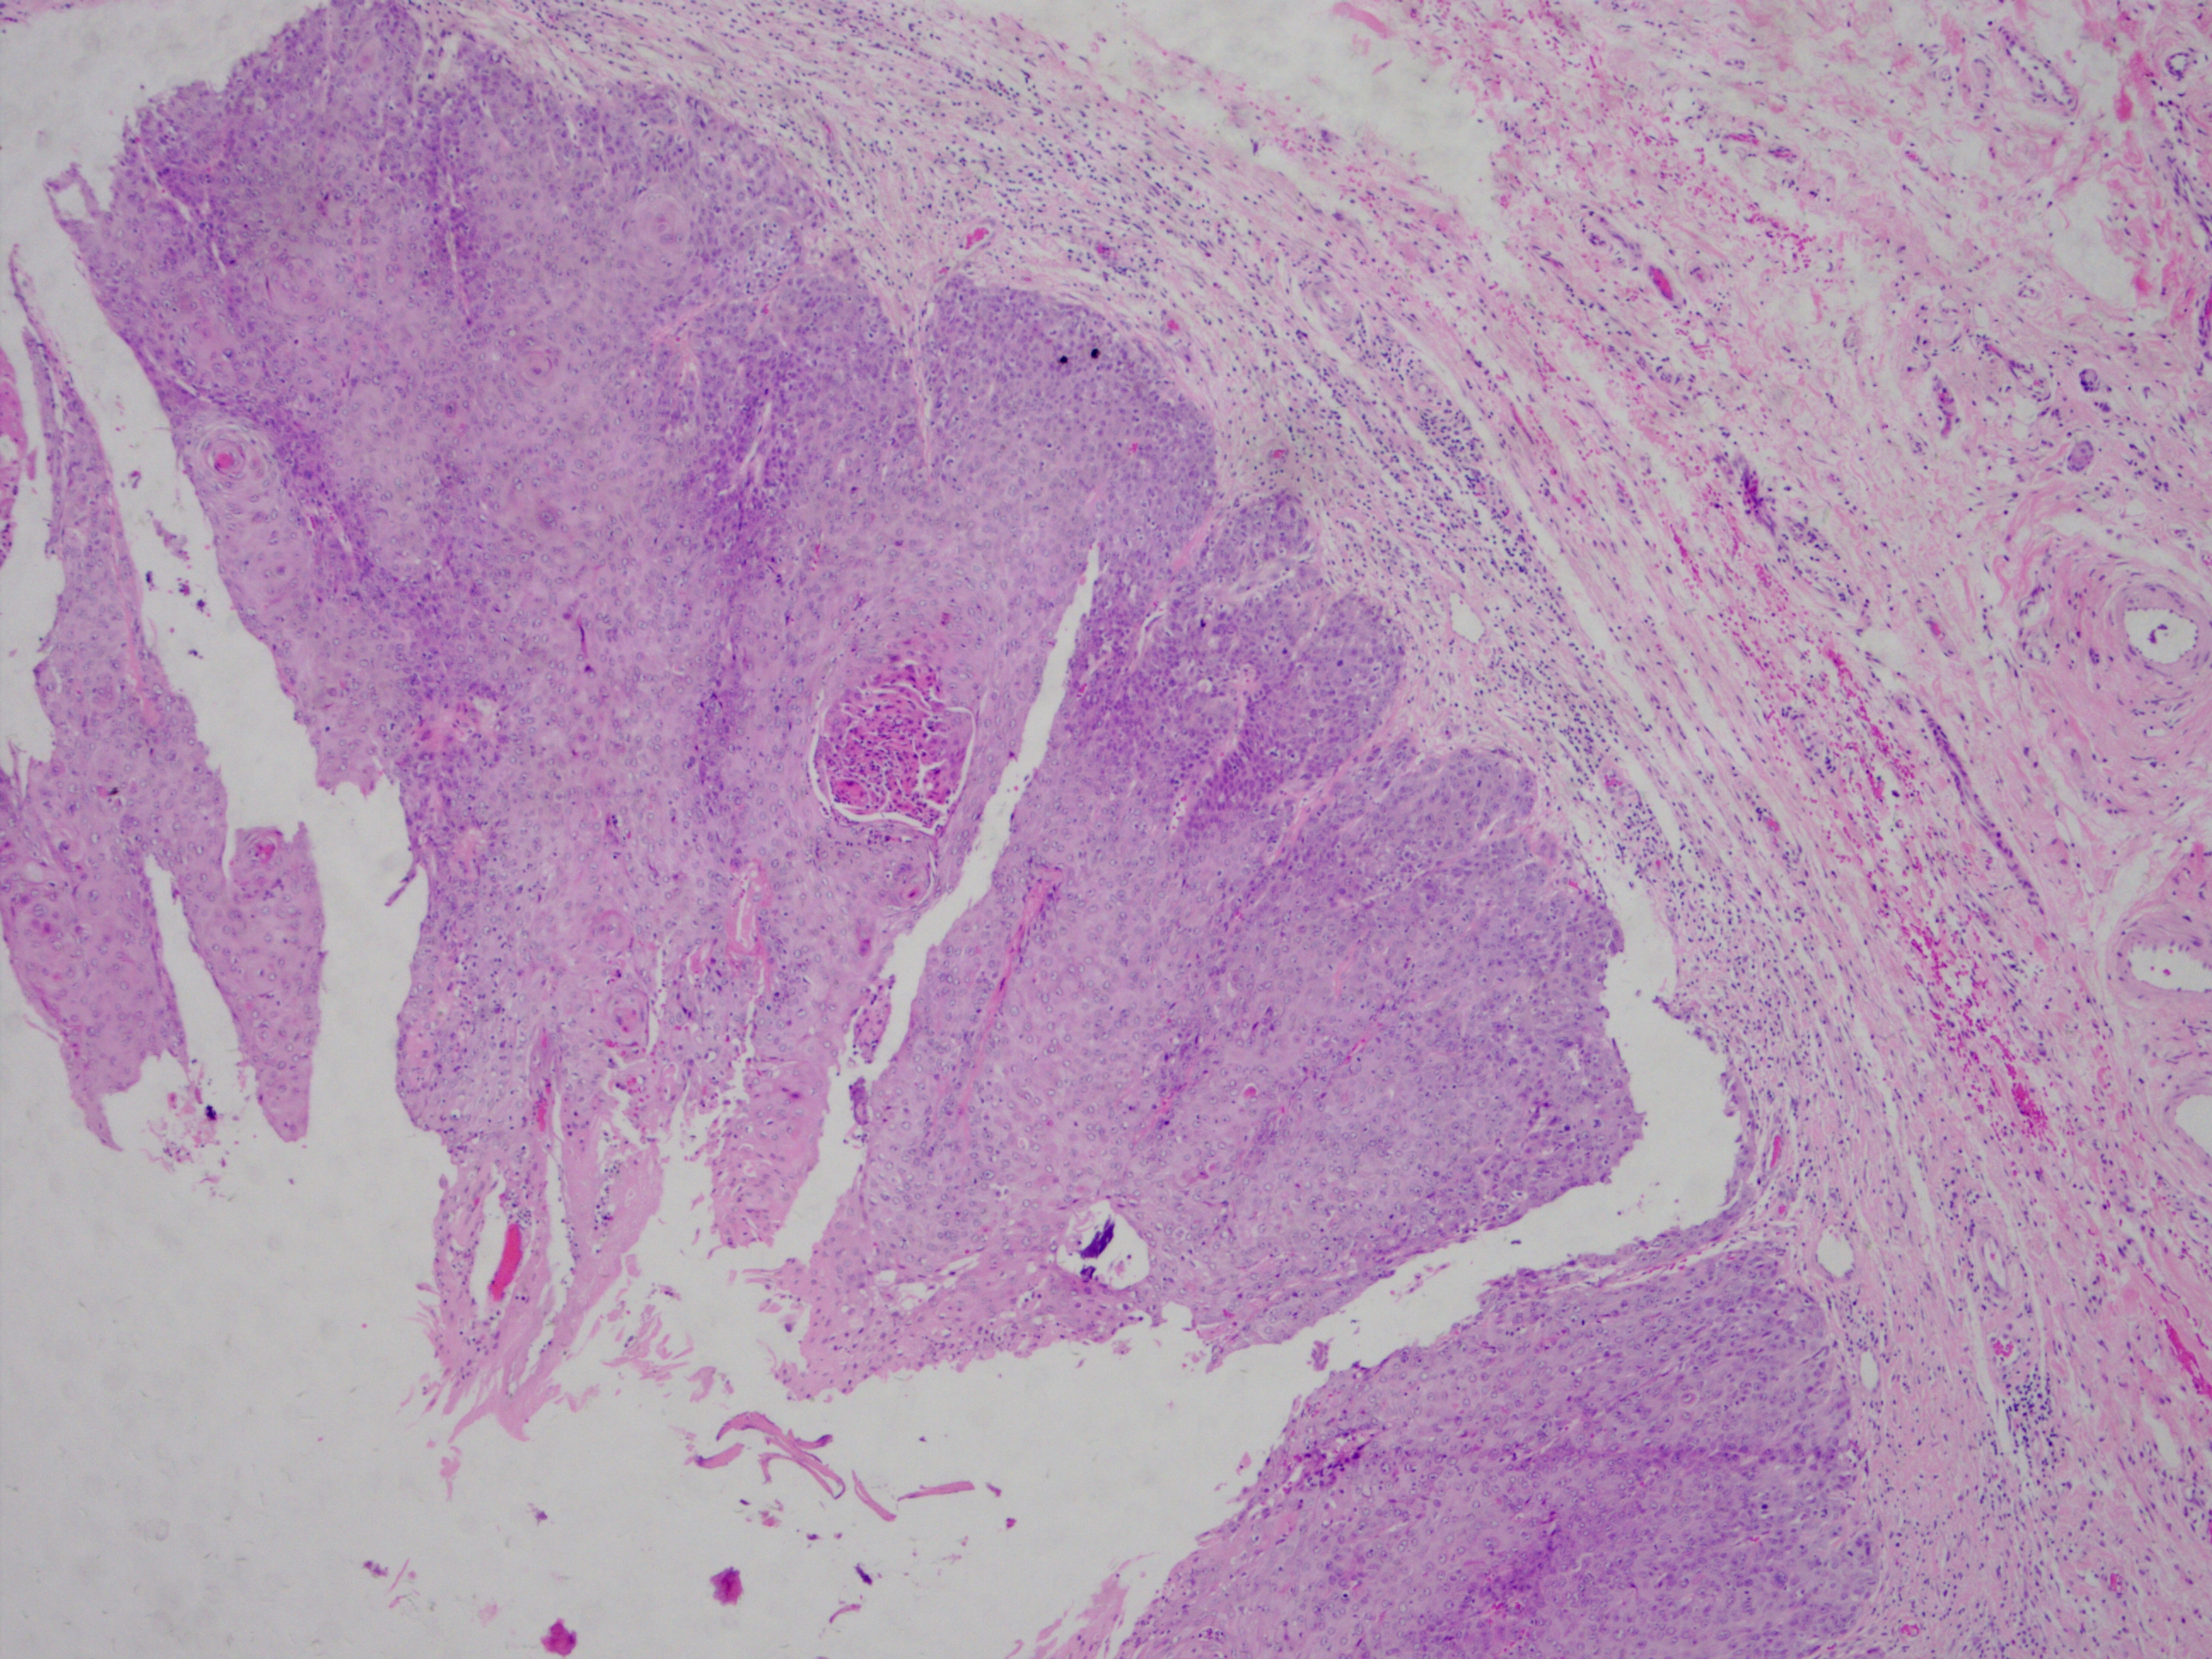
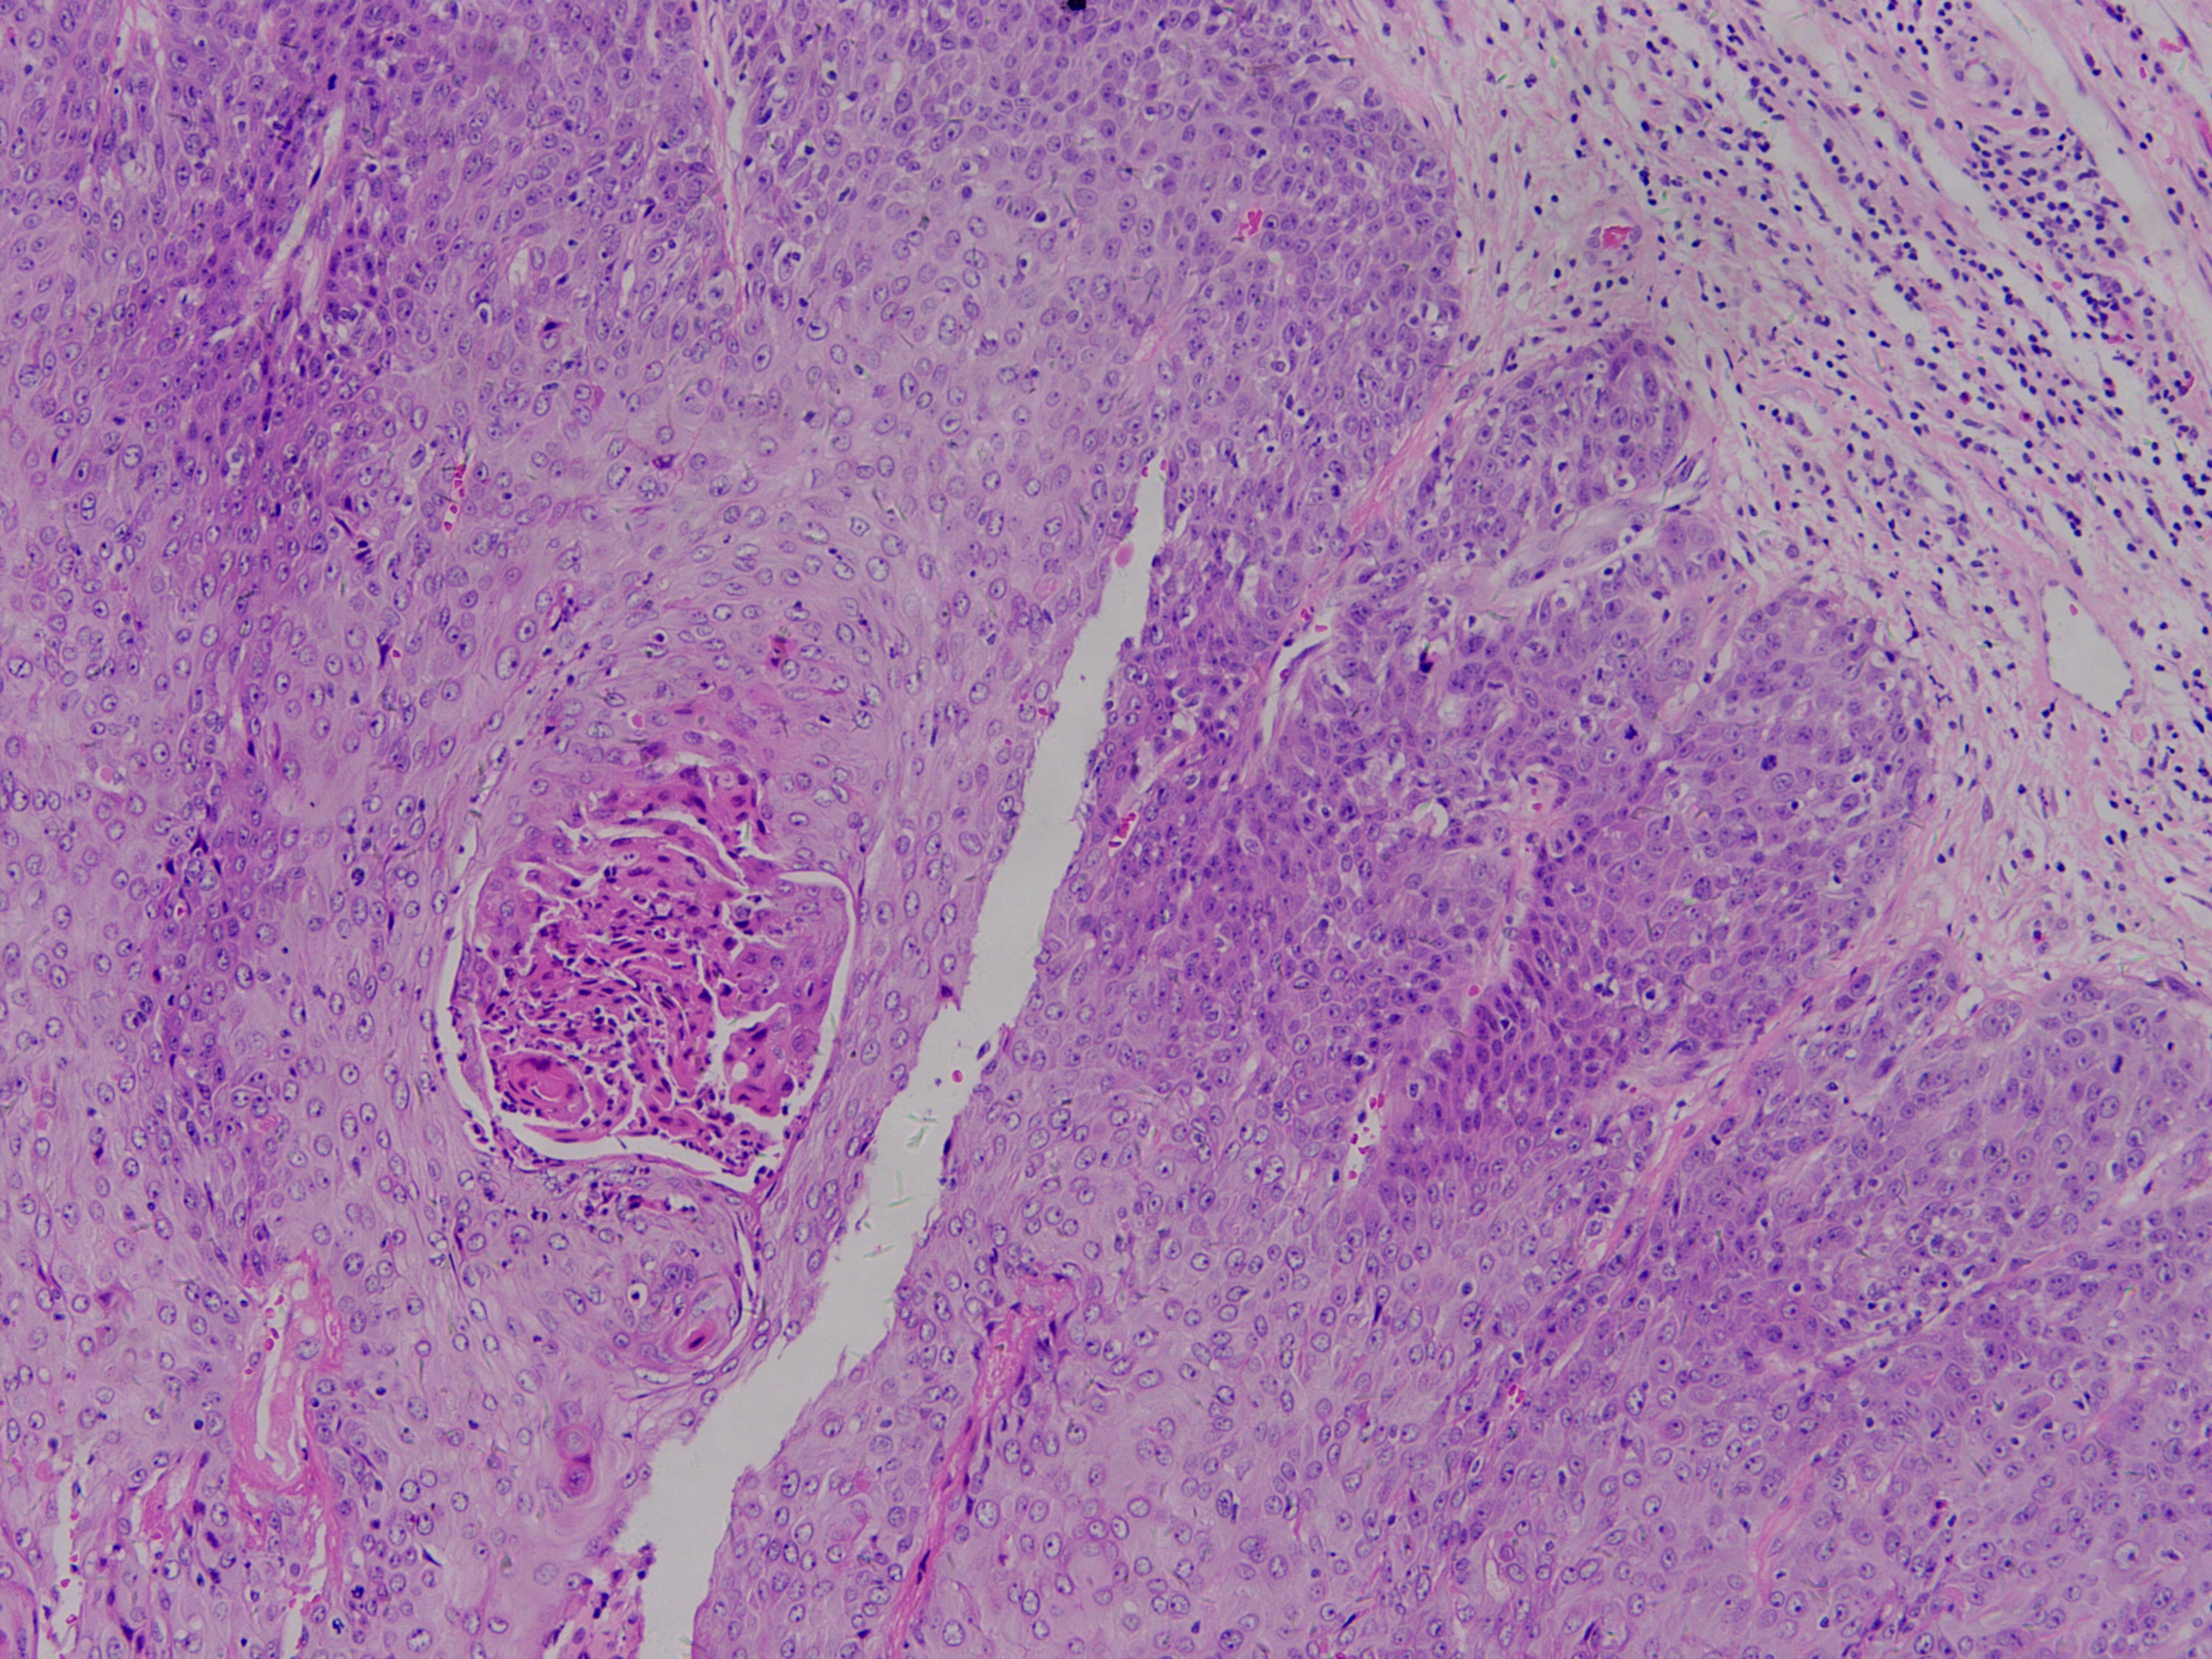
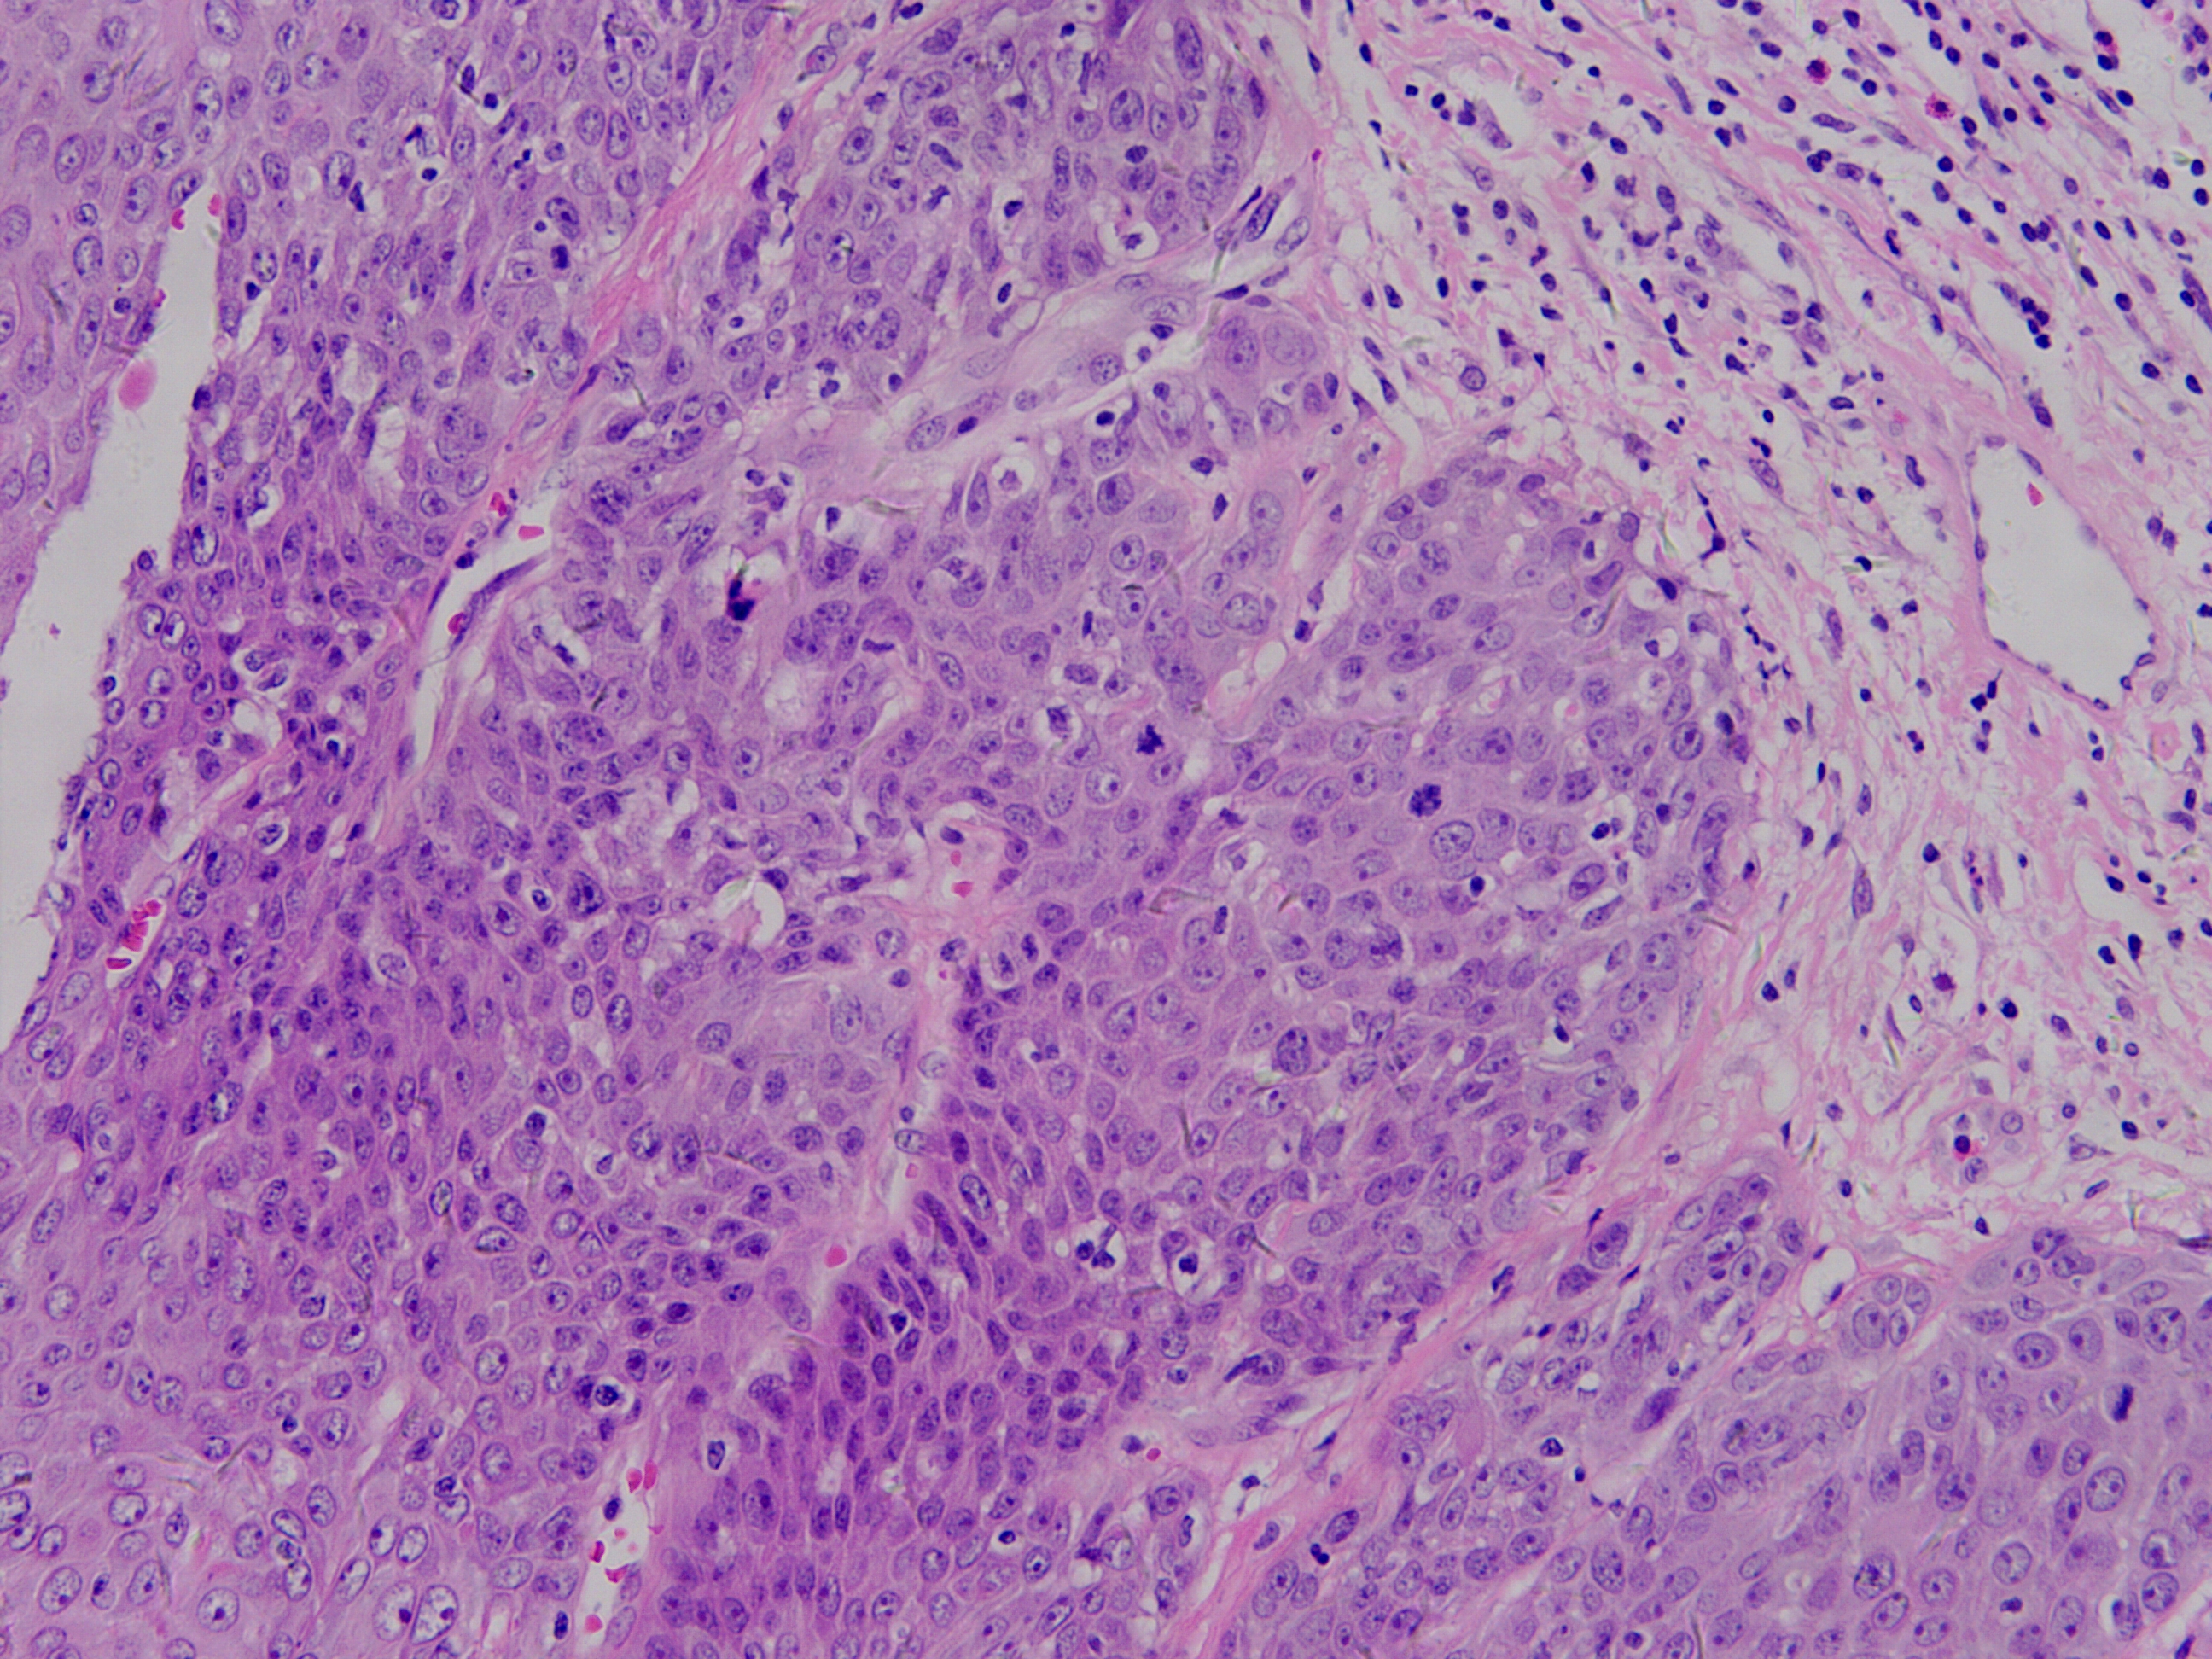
H&E section from the gingiva or jaw showing the tumor core at original magnifications of x40, x100 and x200, in that order.
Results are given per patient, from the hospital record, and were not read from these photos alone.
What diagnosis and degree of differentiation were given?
Squamous cell carcinoma, moderately differentiated.
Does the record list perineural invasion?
No.
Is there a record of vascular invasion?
No.
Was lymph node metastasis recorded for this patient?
No.
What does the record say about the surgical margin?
Negative.